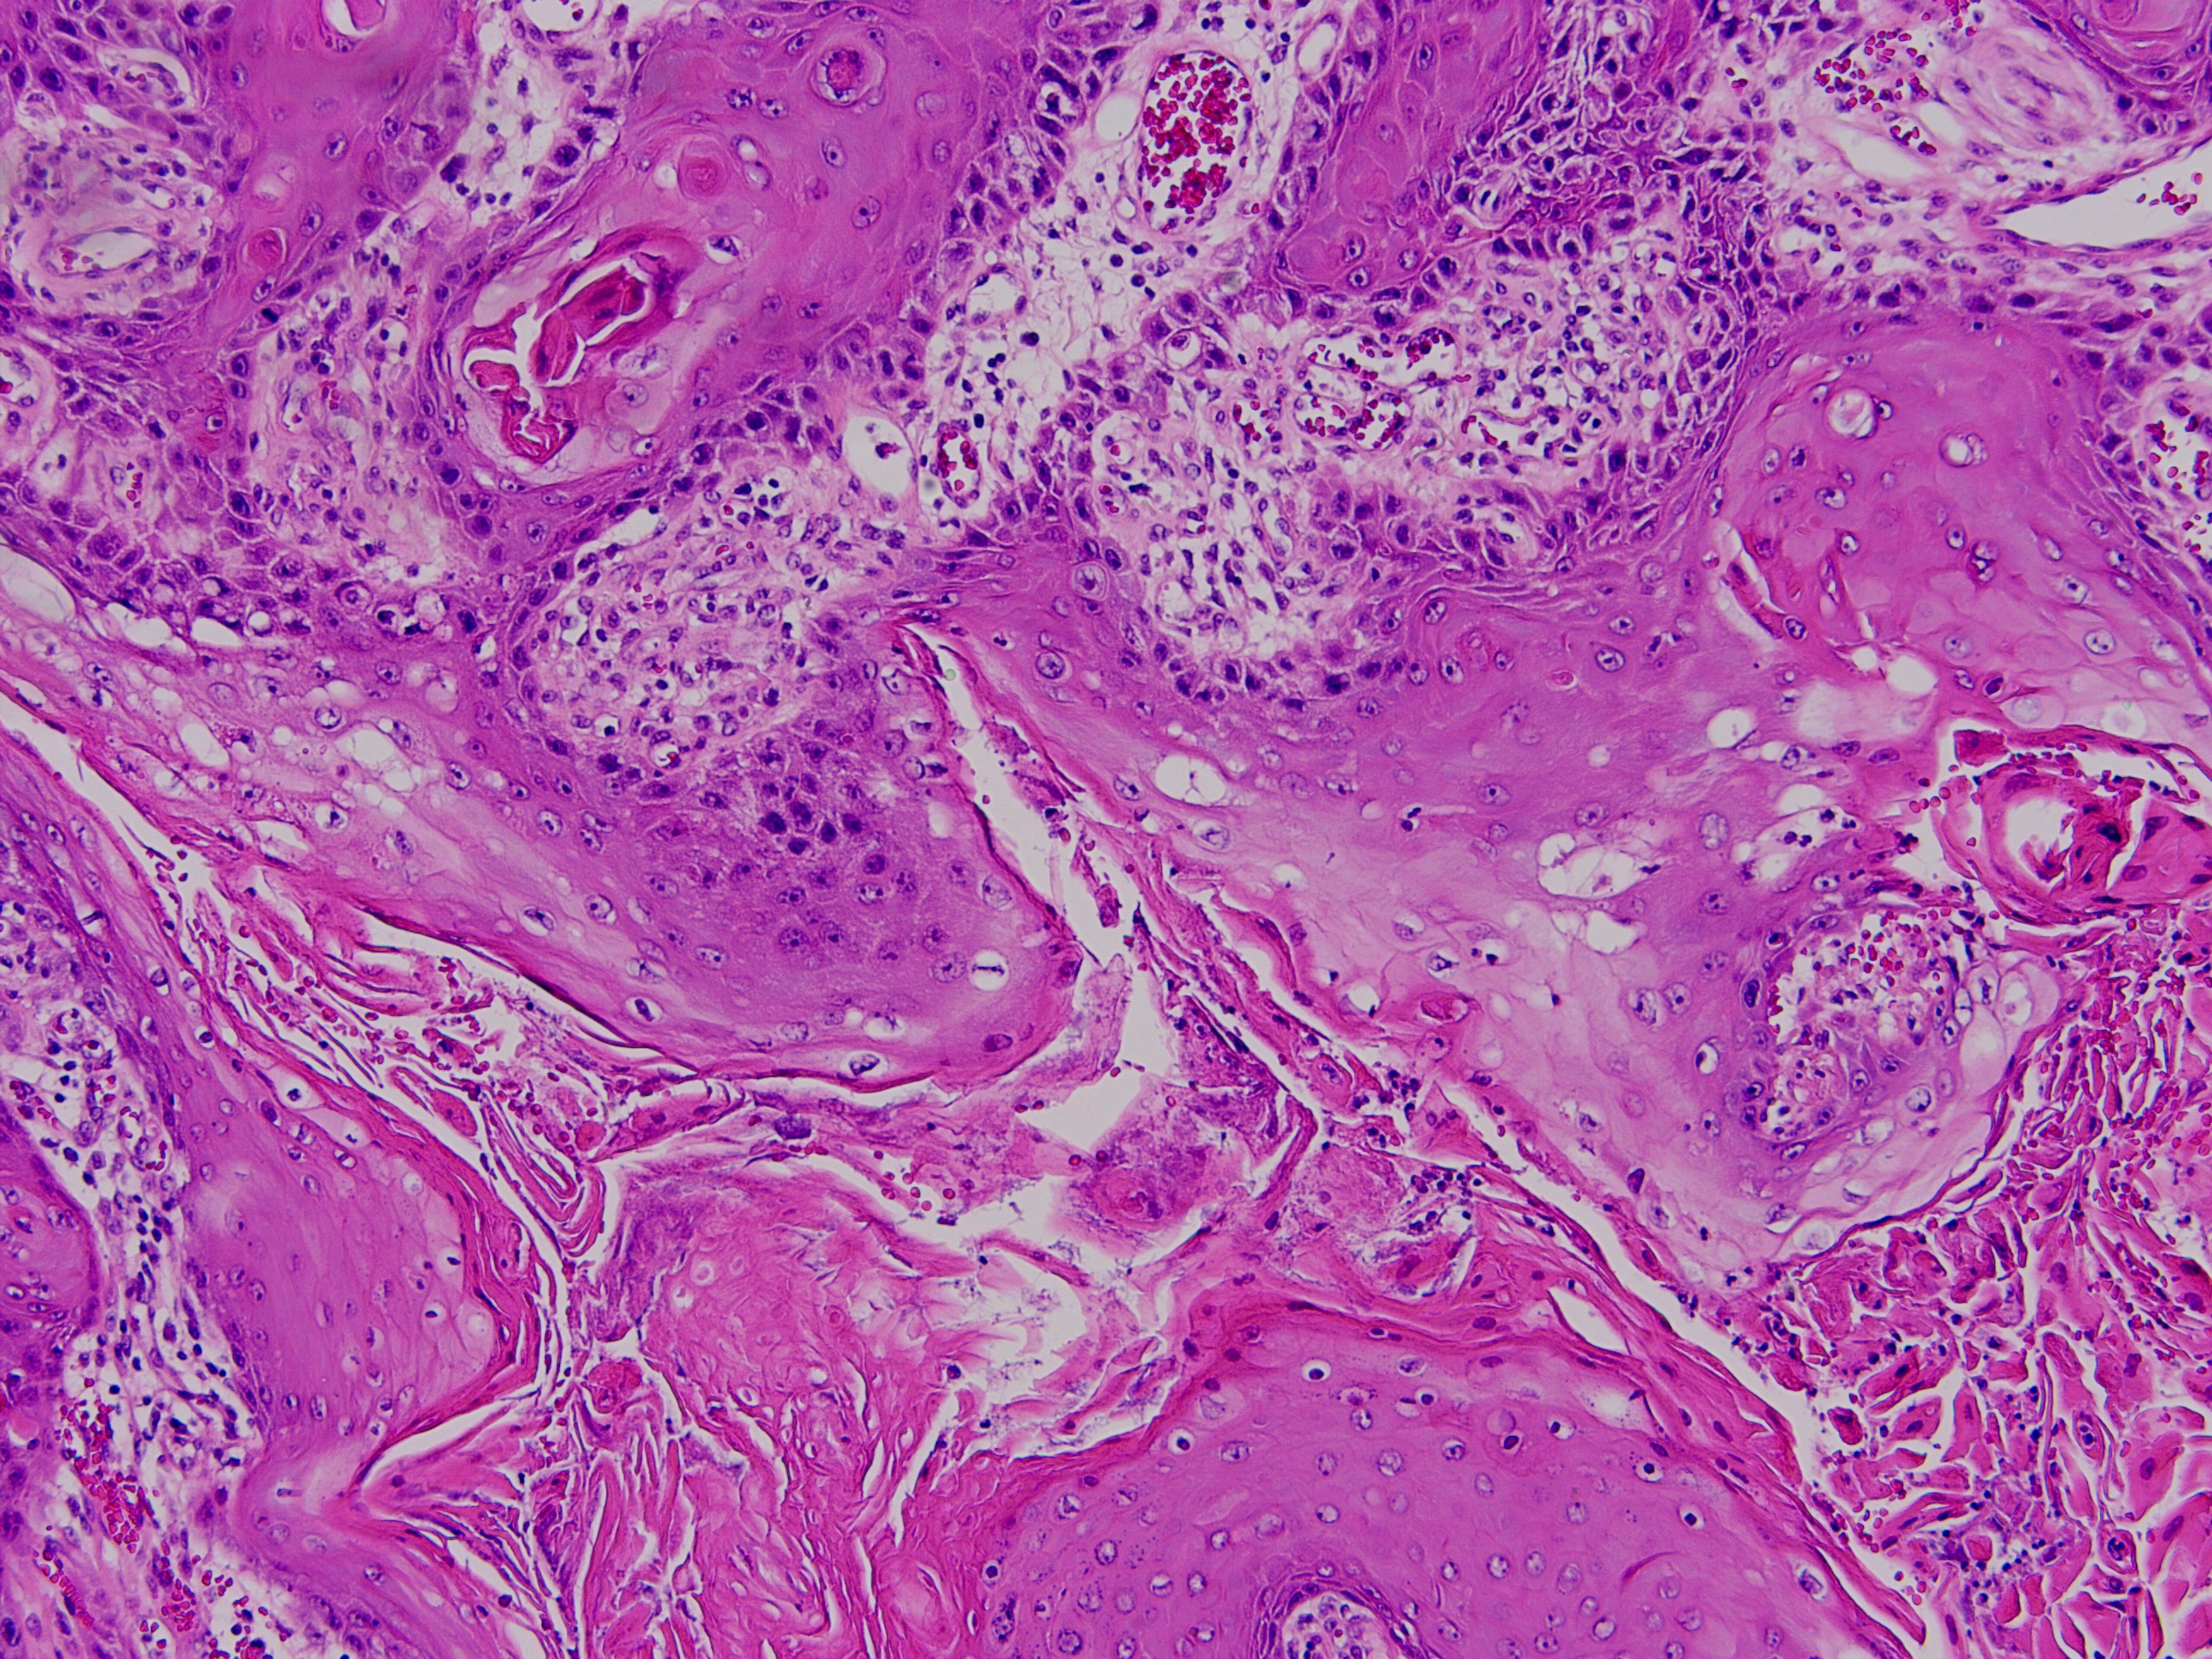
(H&E, total magnification 100×)
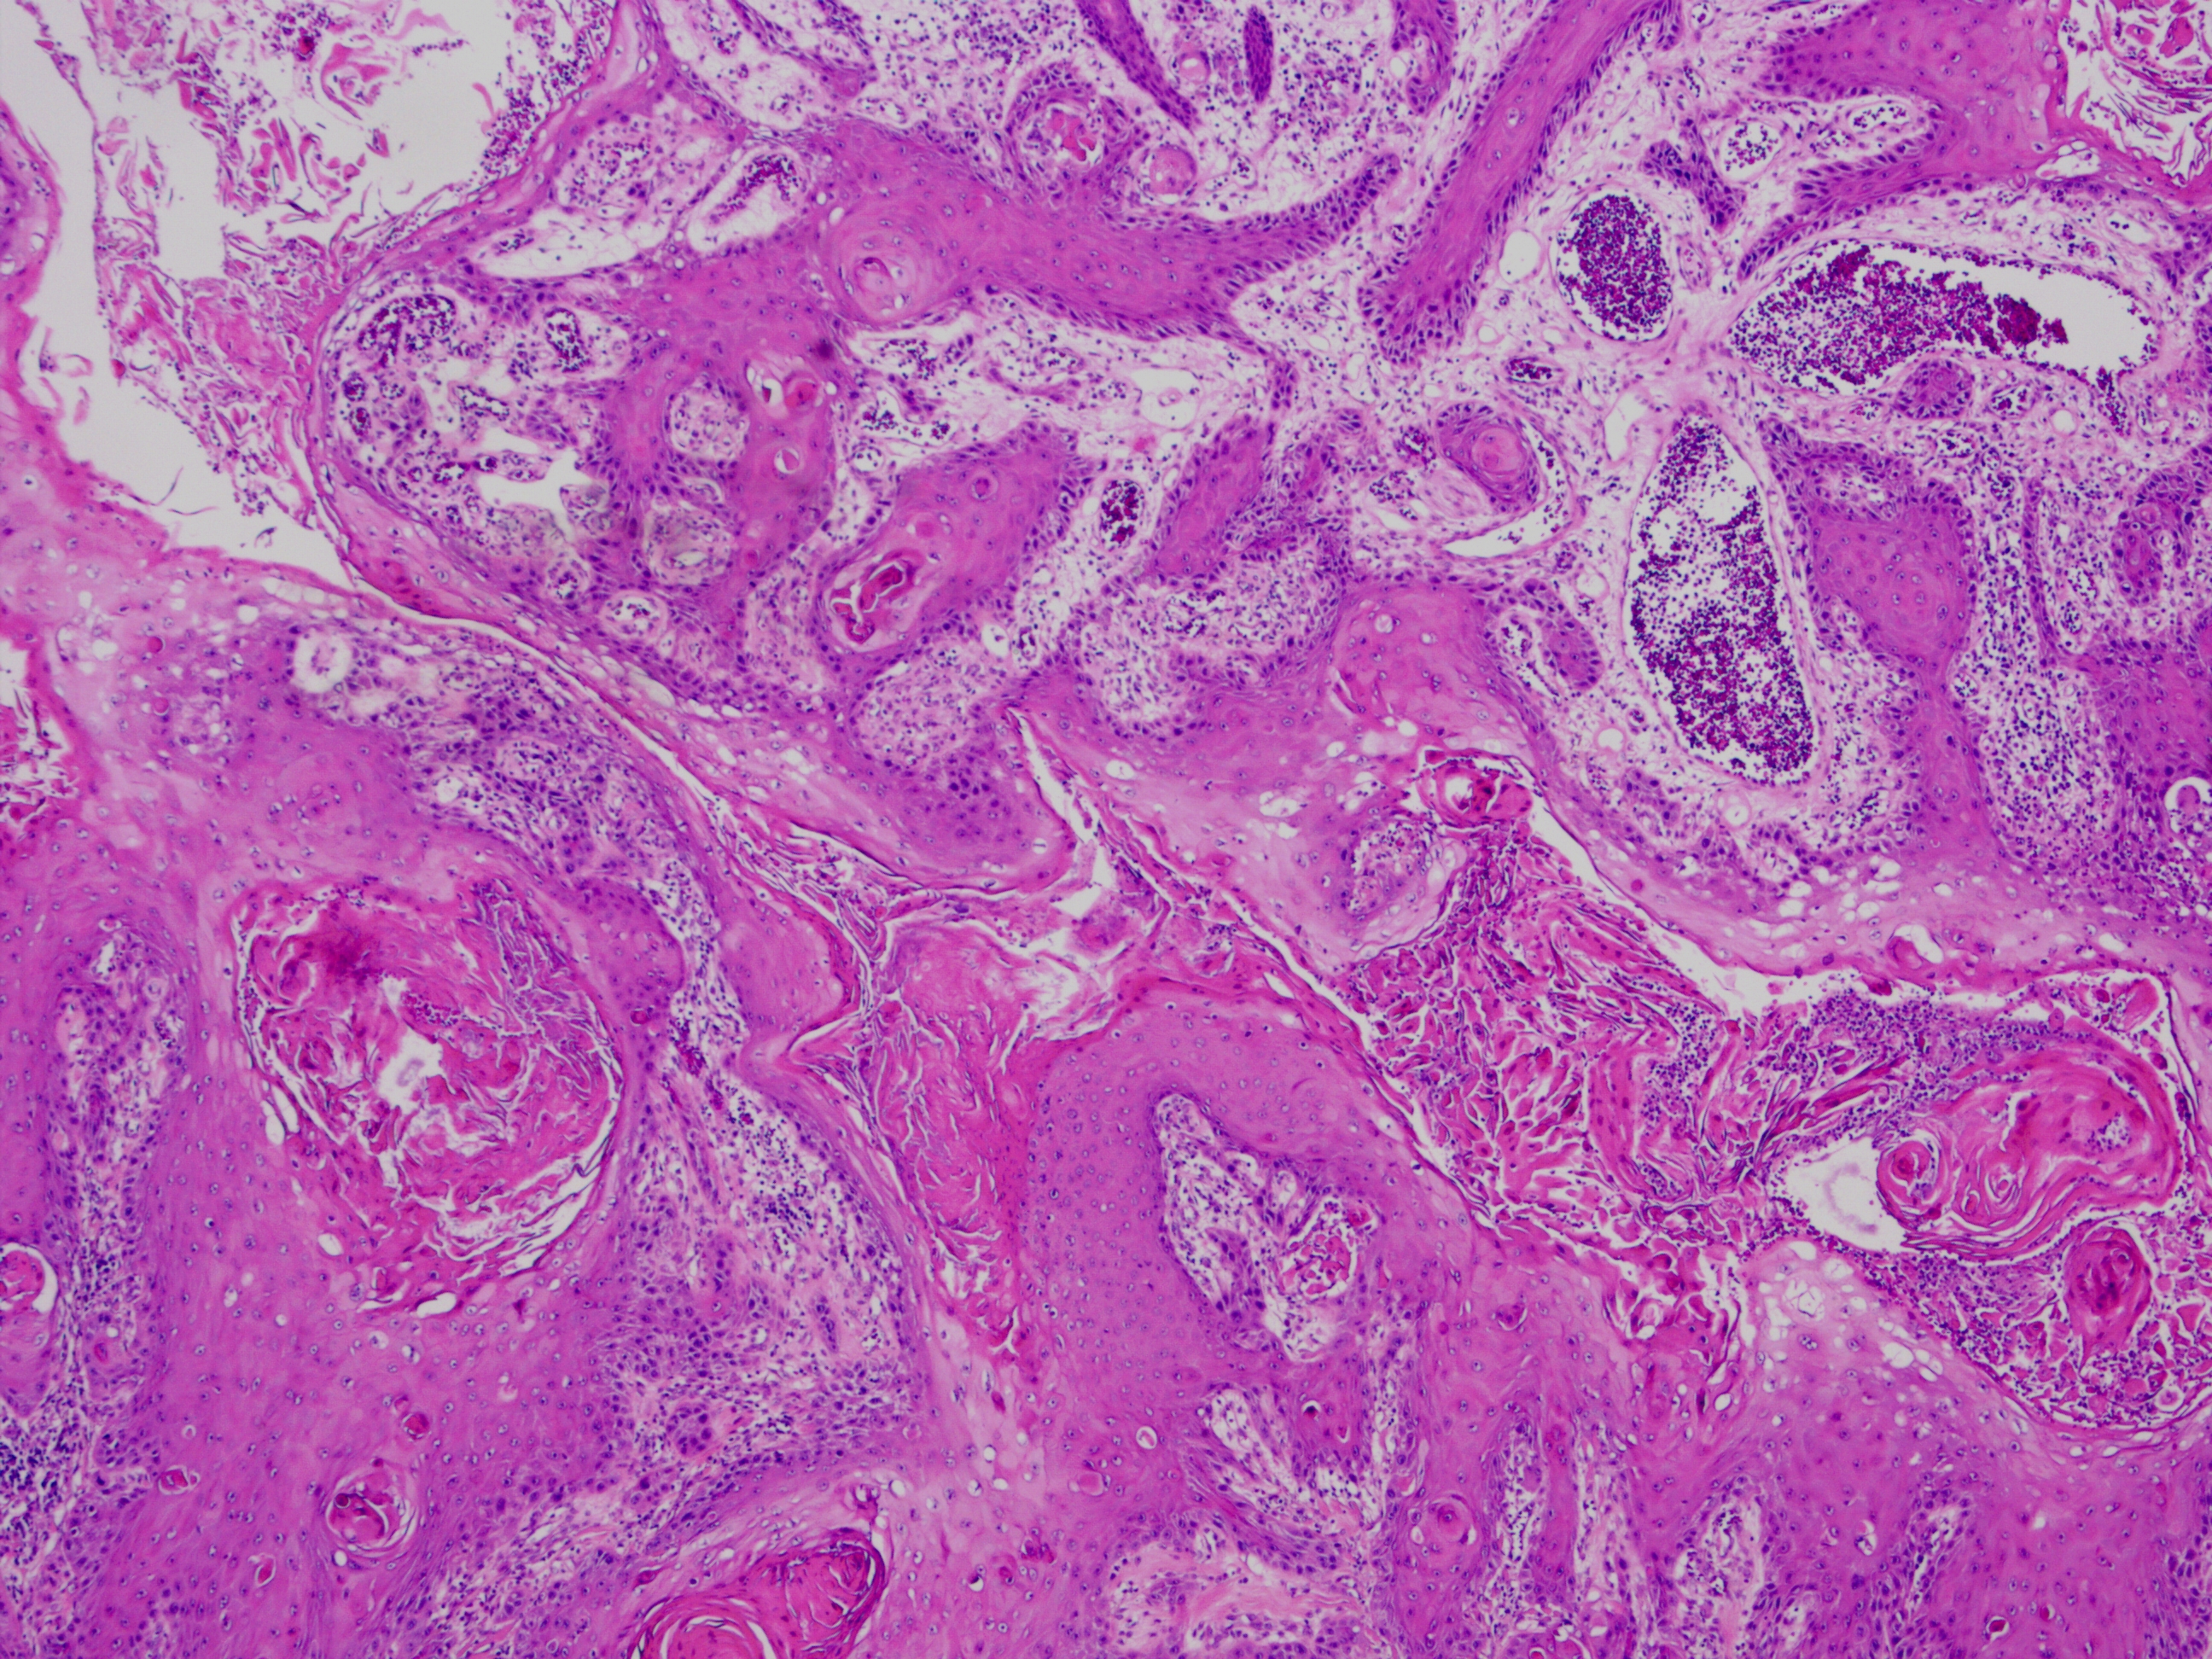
(H&E, total magnification 40×)
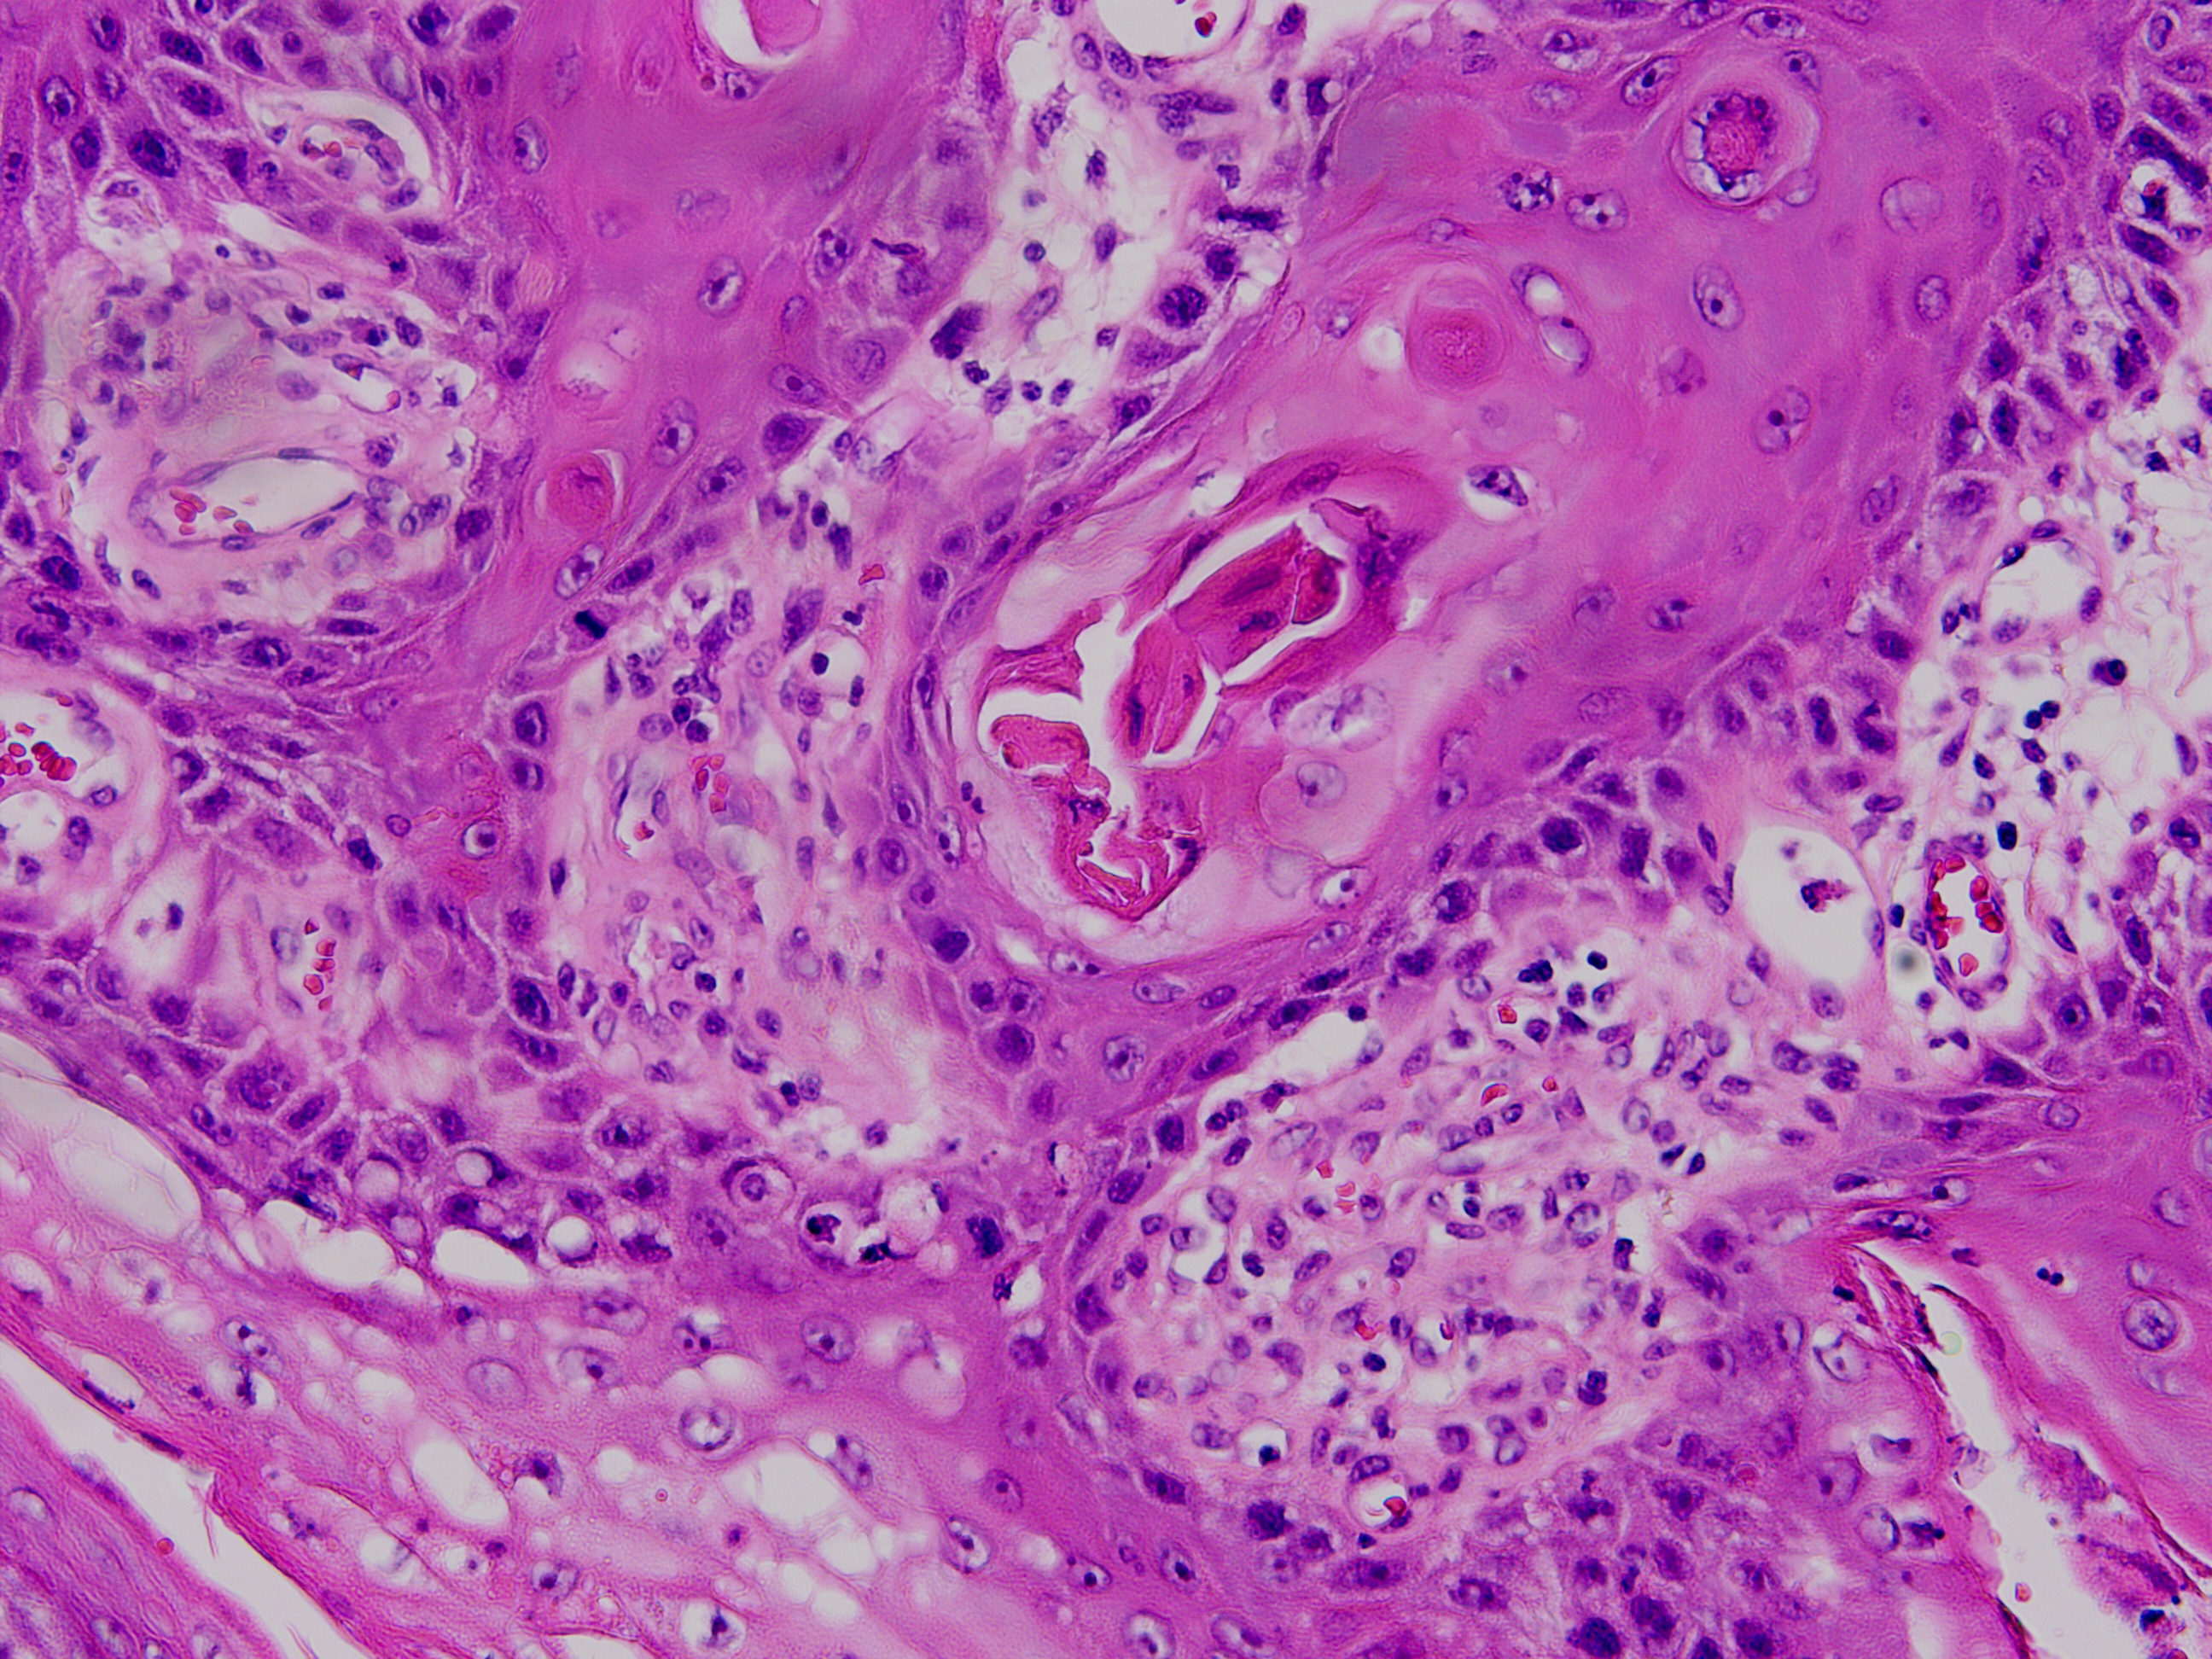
(H&E, total magnification 200×)
Hematoxylin and eosin section from the gingiva or jaw, with the center of the lesion photographed through the microscope.
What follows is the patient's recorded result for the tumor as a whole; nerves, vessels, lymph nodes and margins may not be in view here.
{"diagnosis": "squamous cell carcinoma", "differentiation": "moderately differentiated", "recorded_in_chart": {"perineural_invasion": false, "vascular_invasion": false, "lymph_node_metastasis": false, "surgical_margin": "clear of tumor"}}